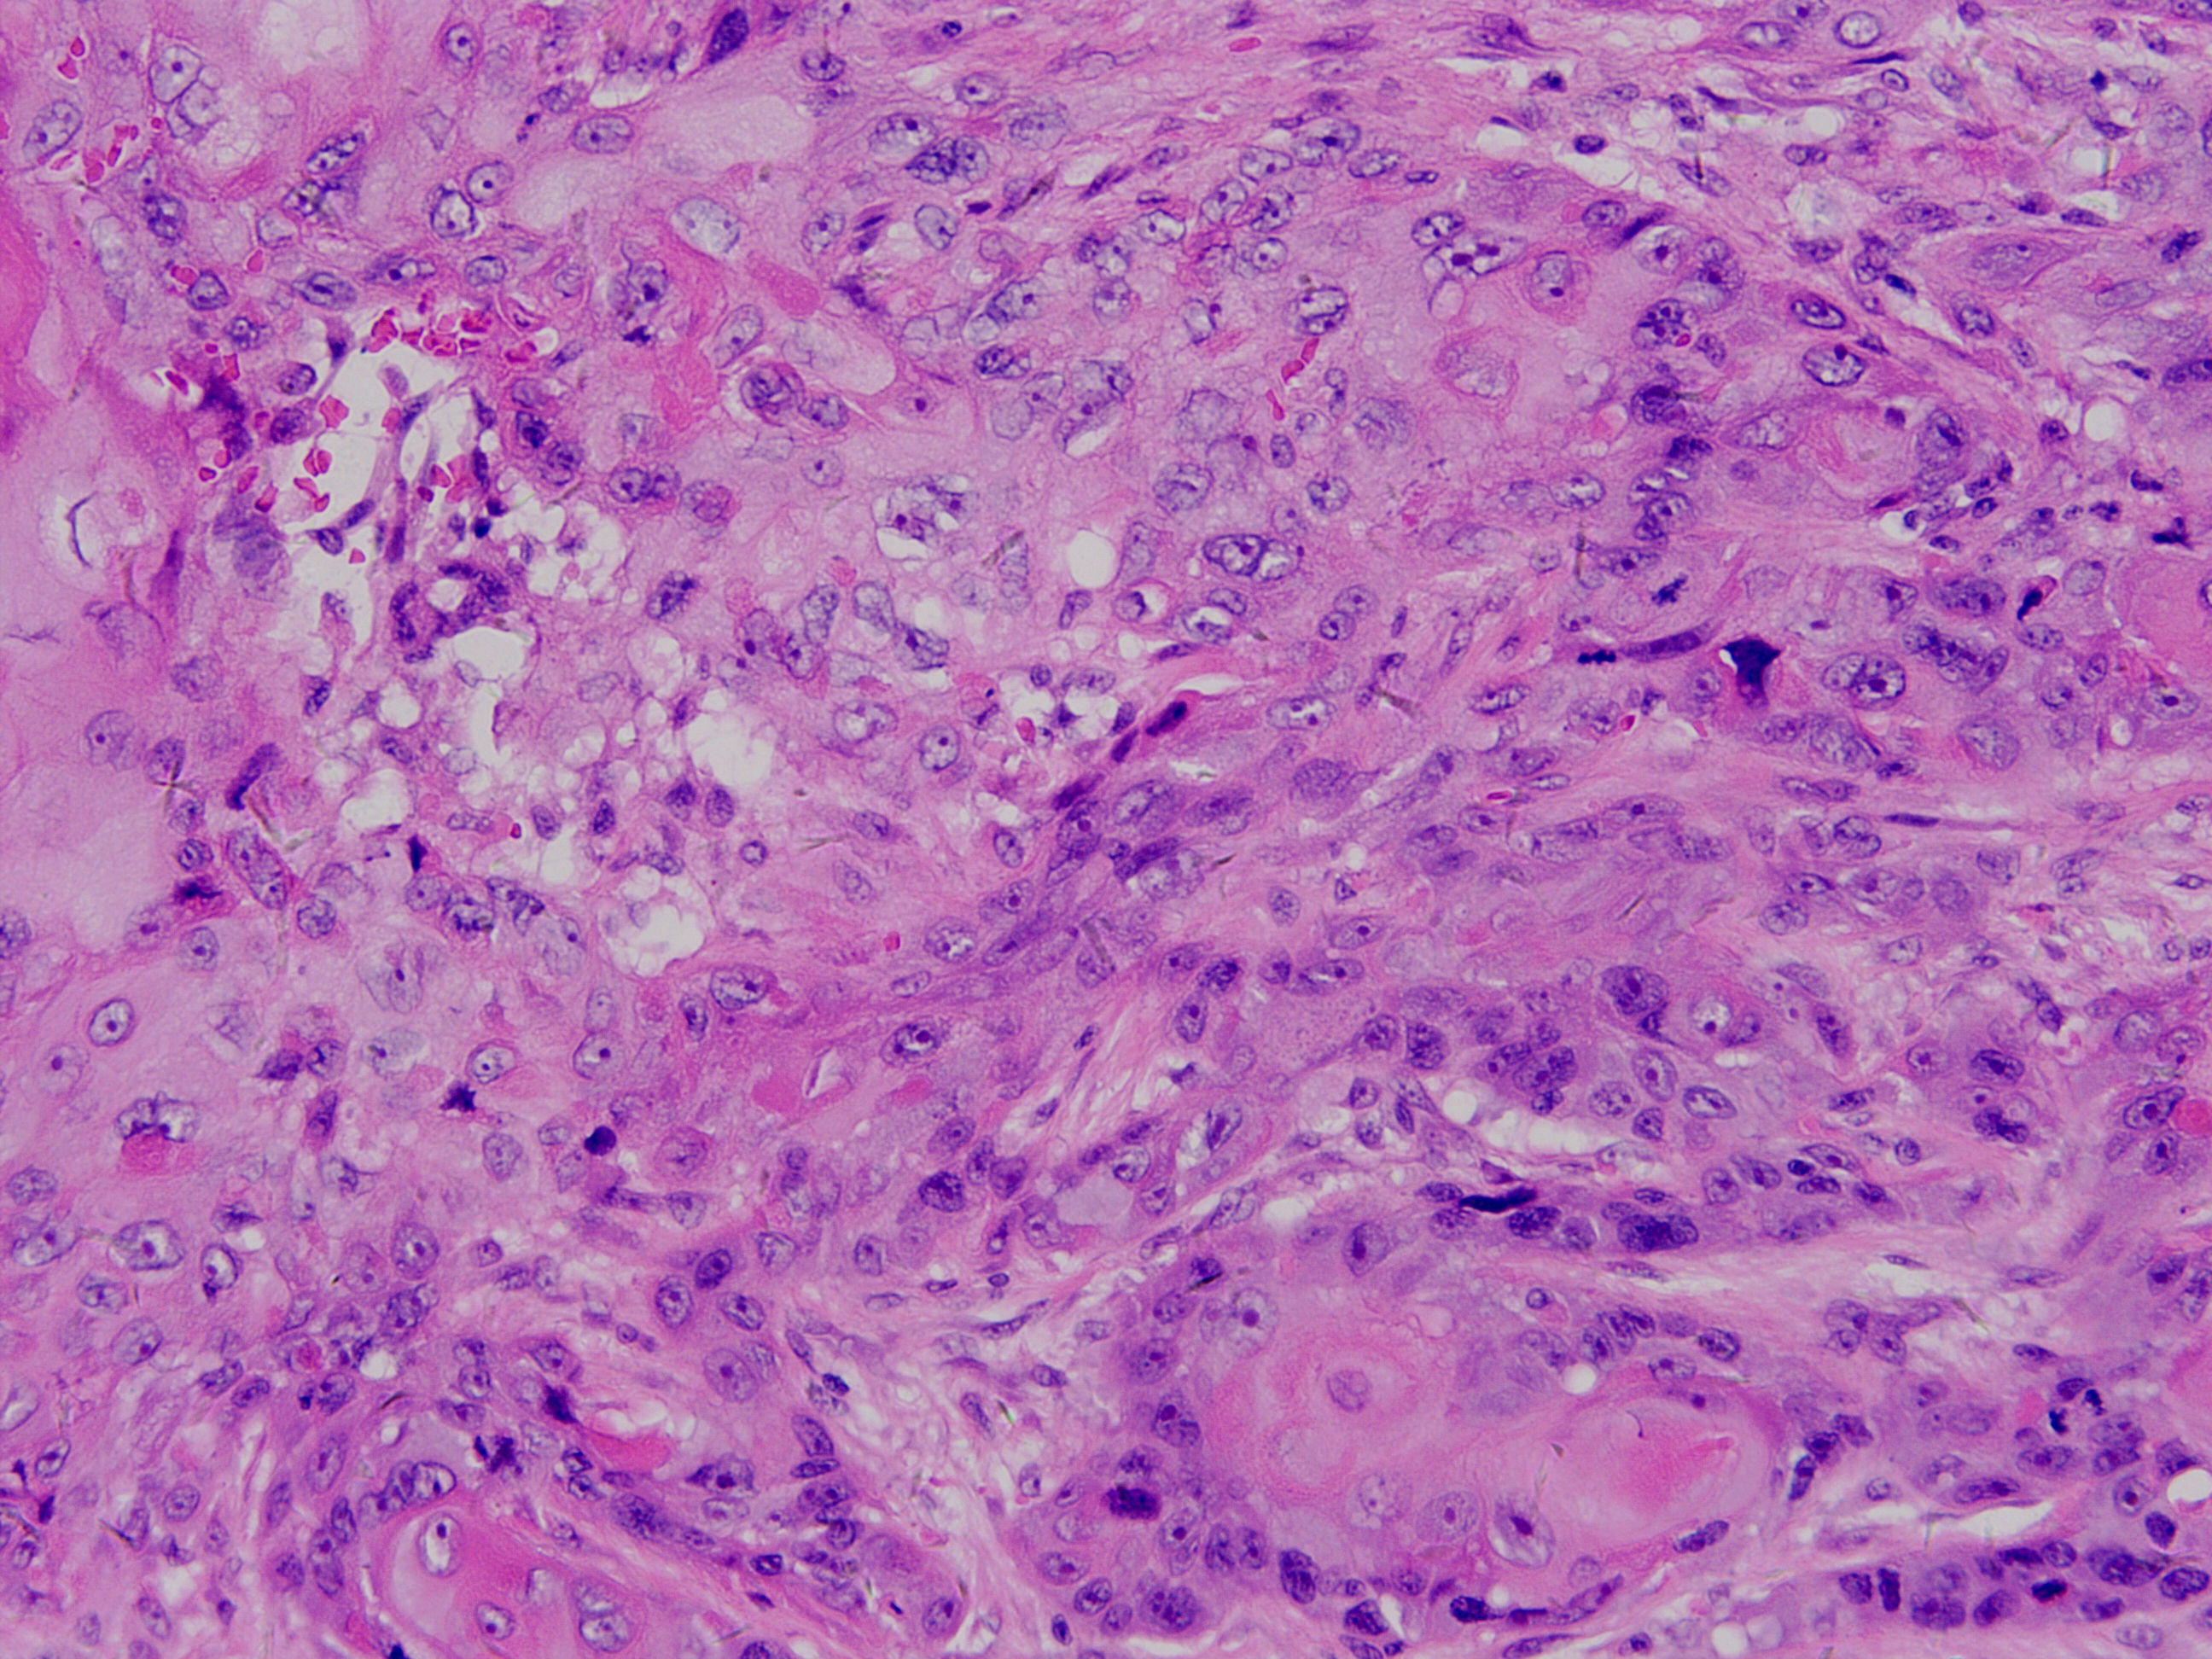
Figure 1. H&E, original magnification x200.
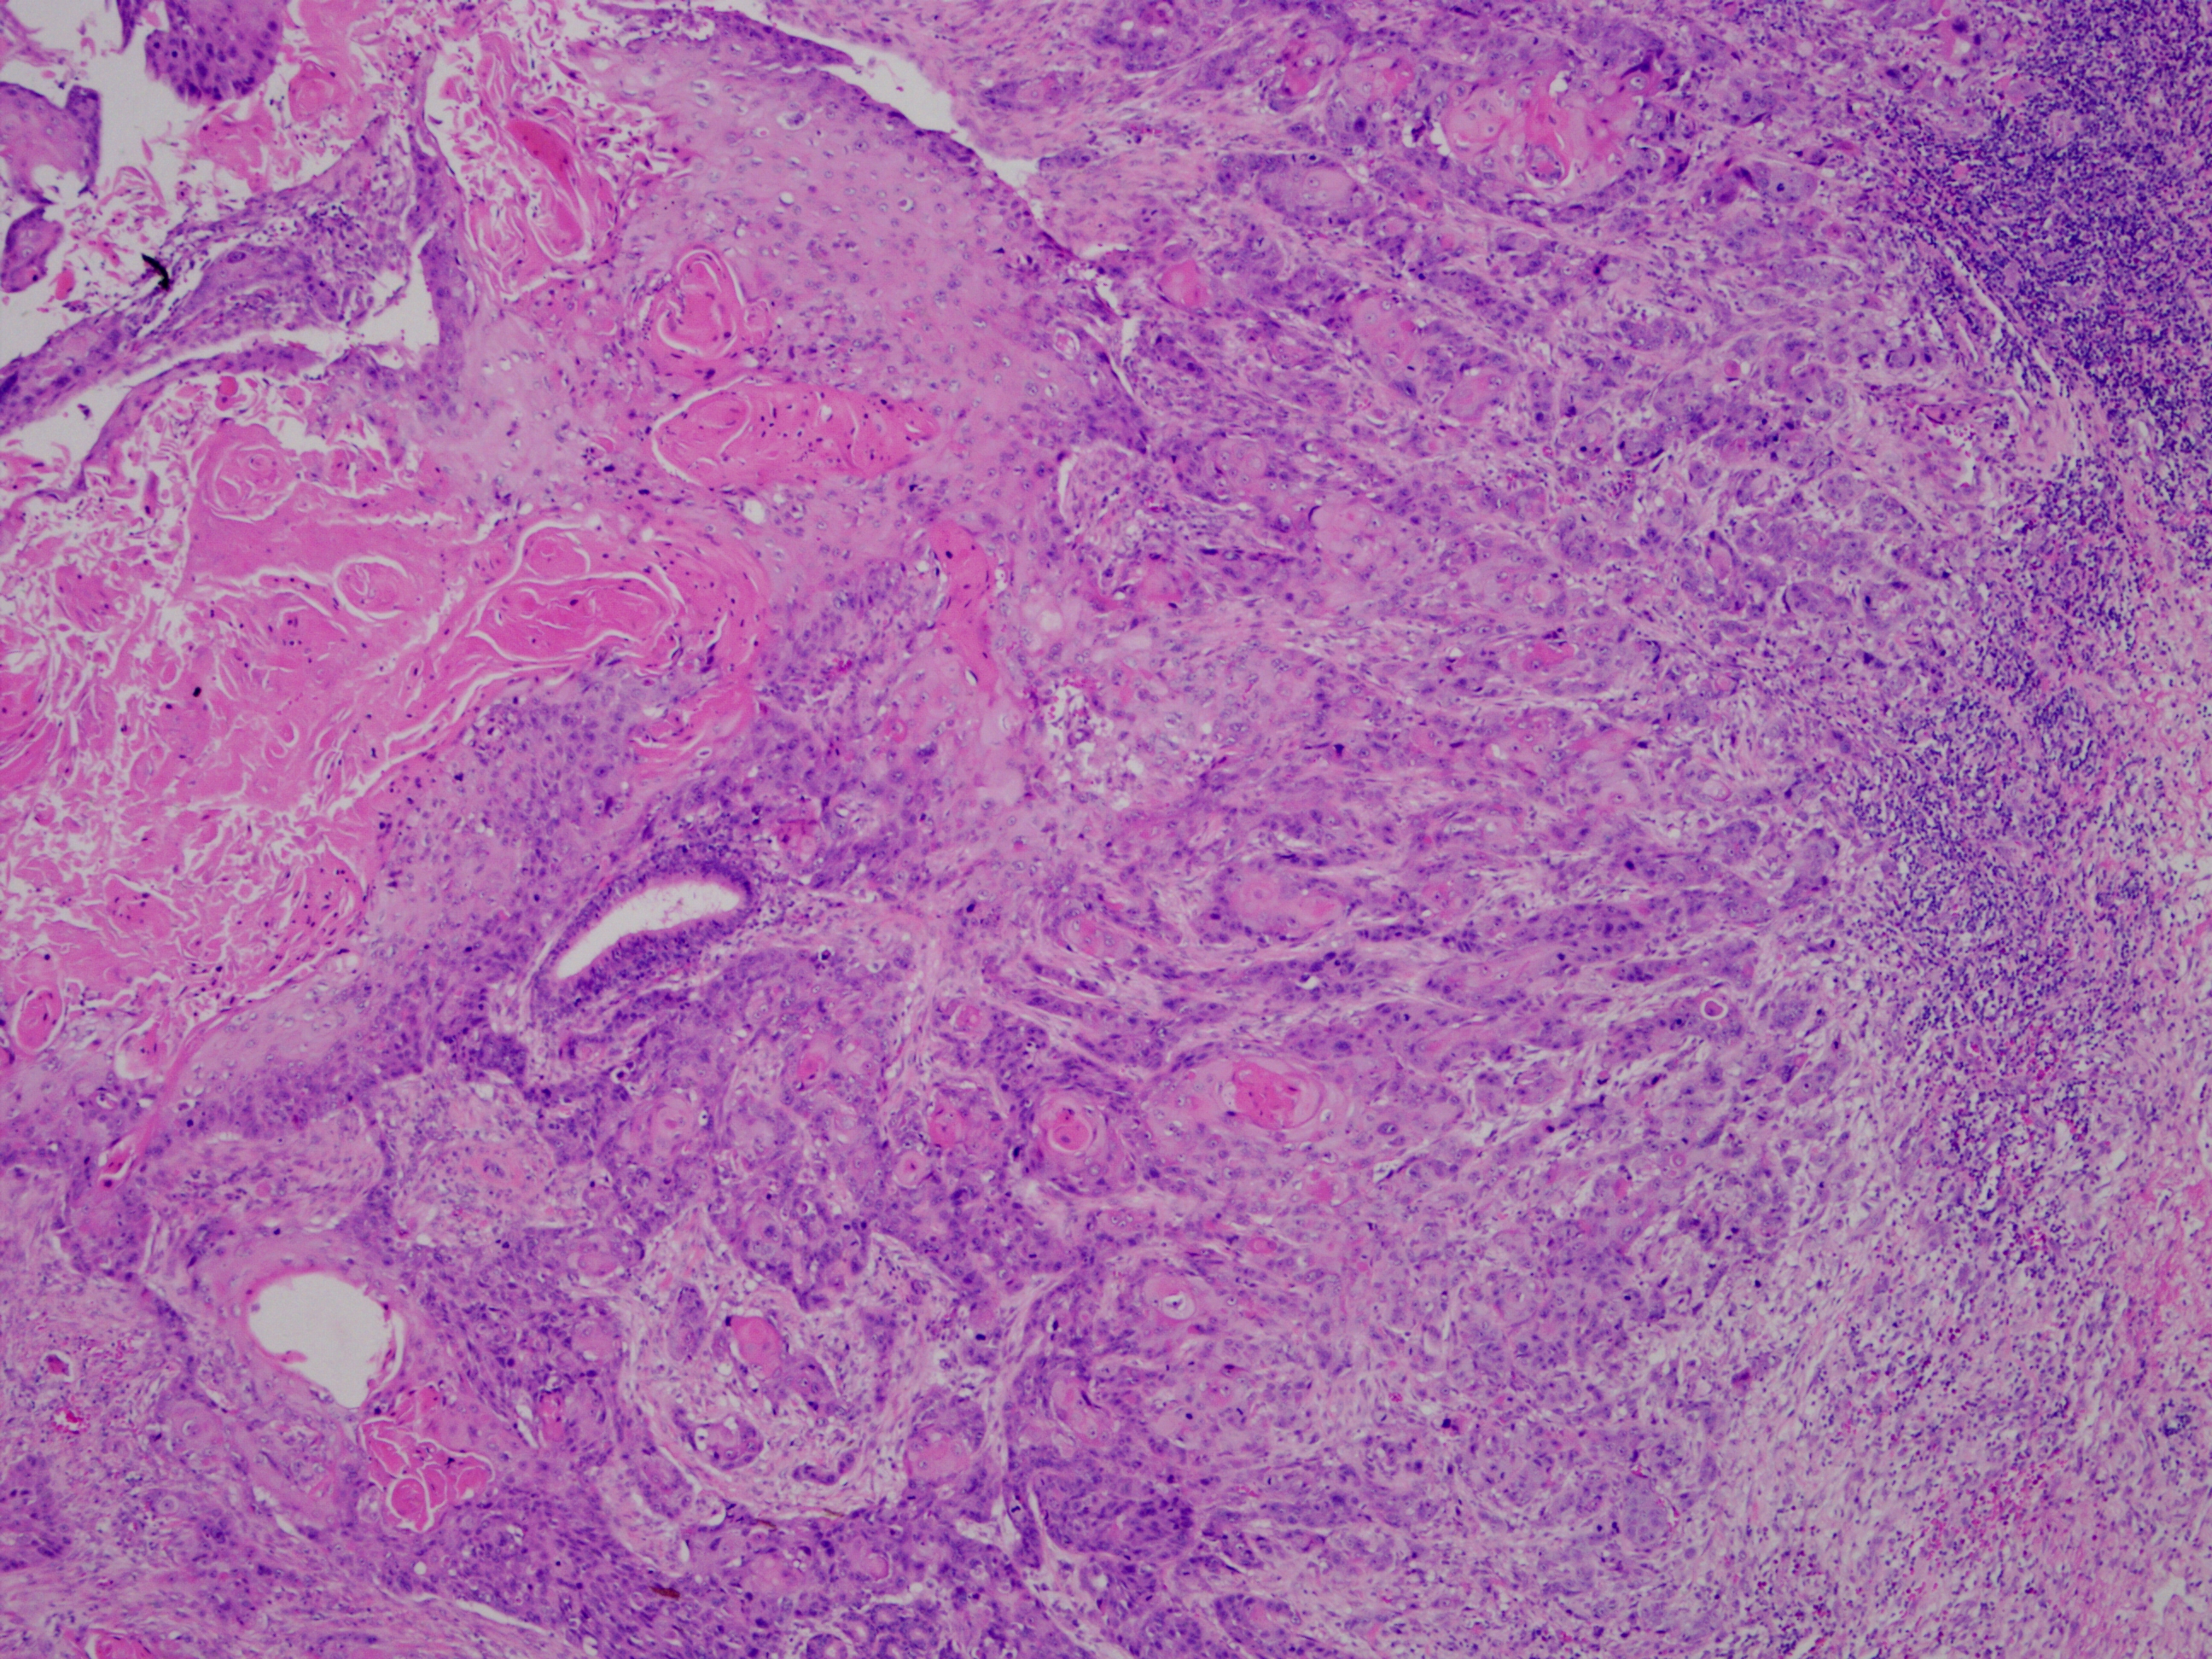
Figure 2. H&E, original magnification x40.
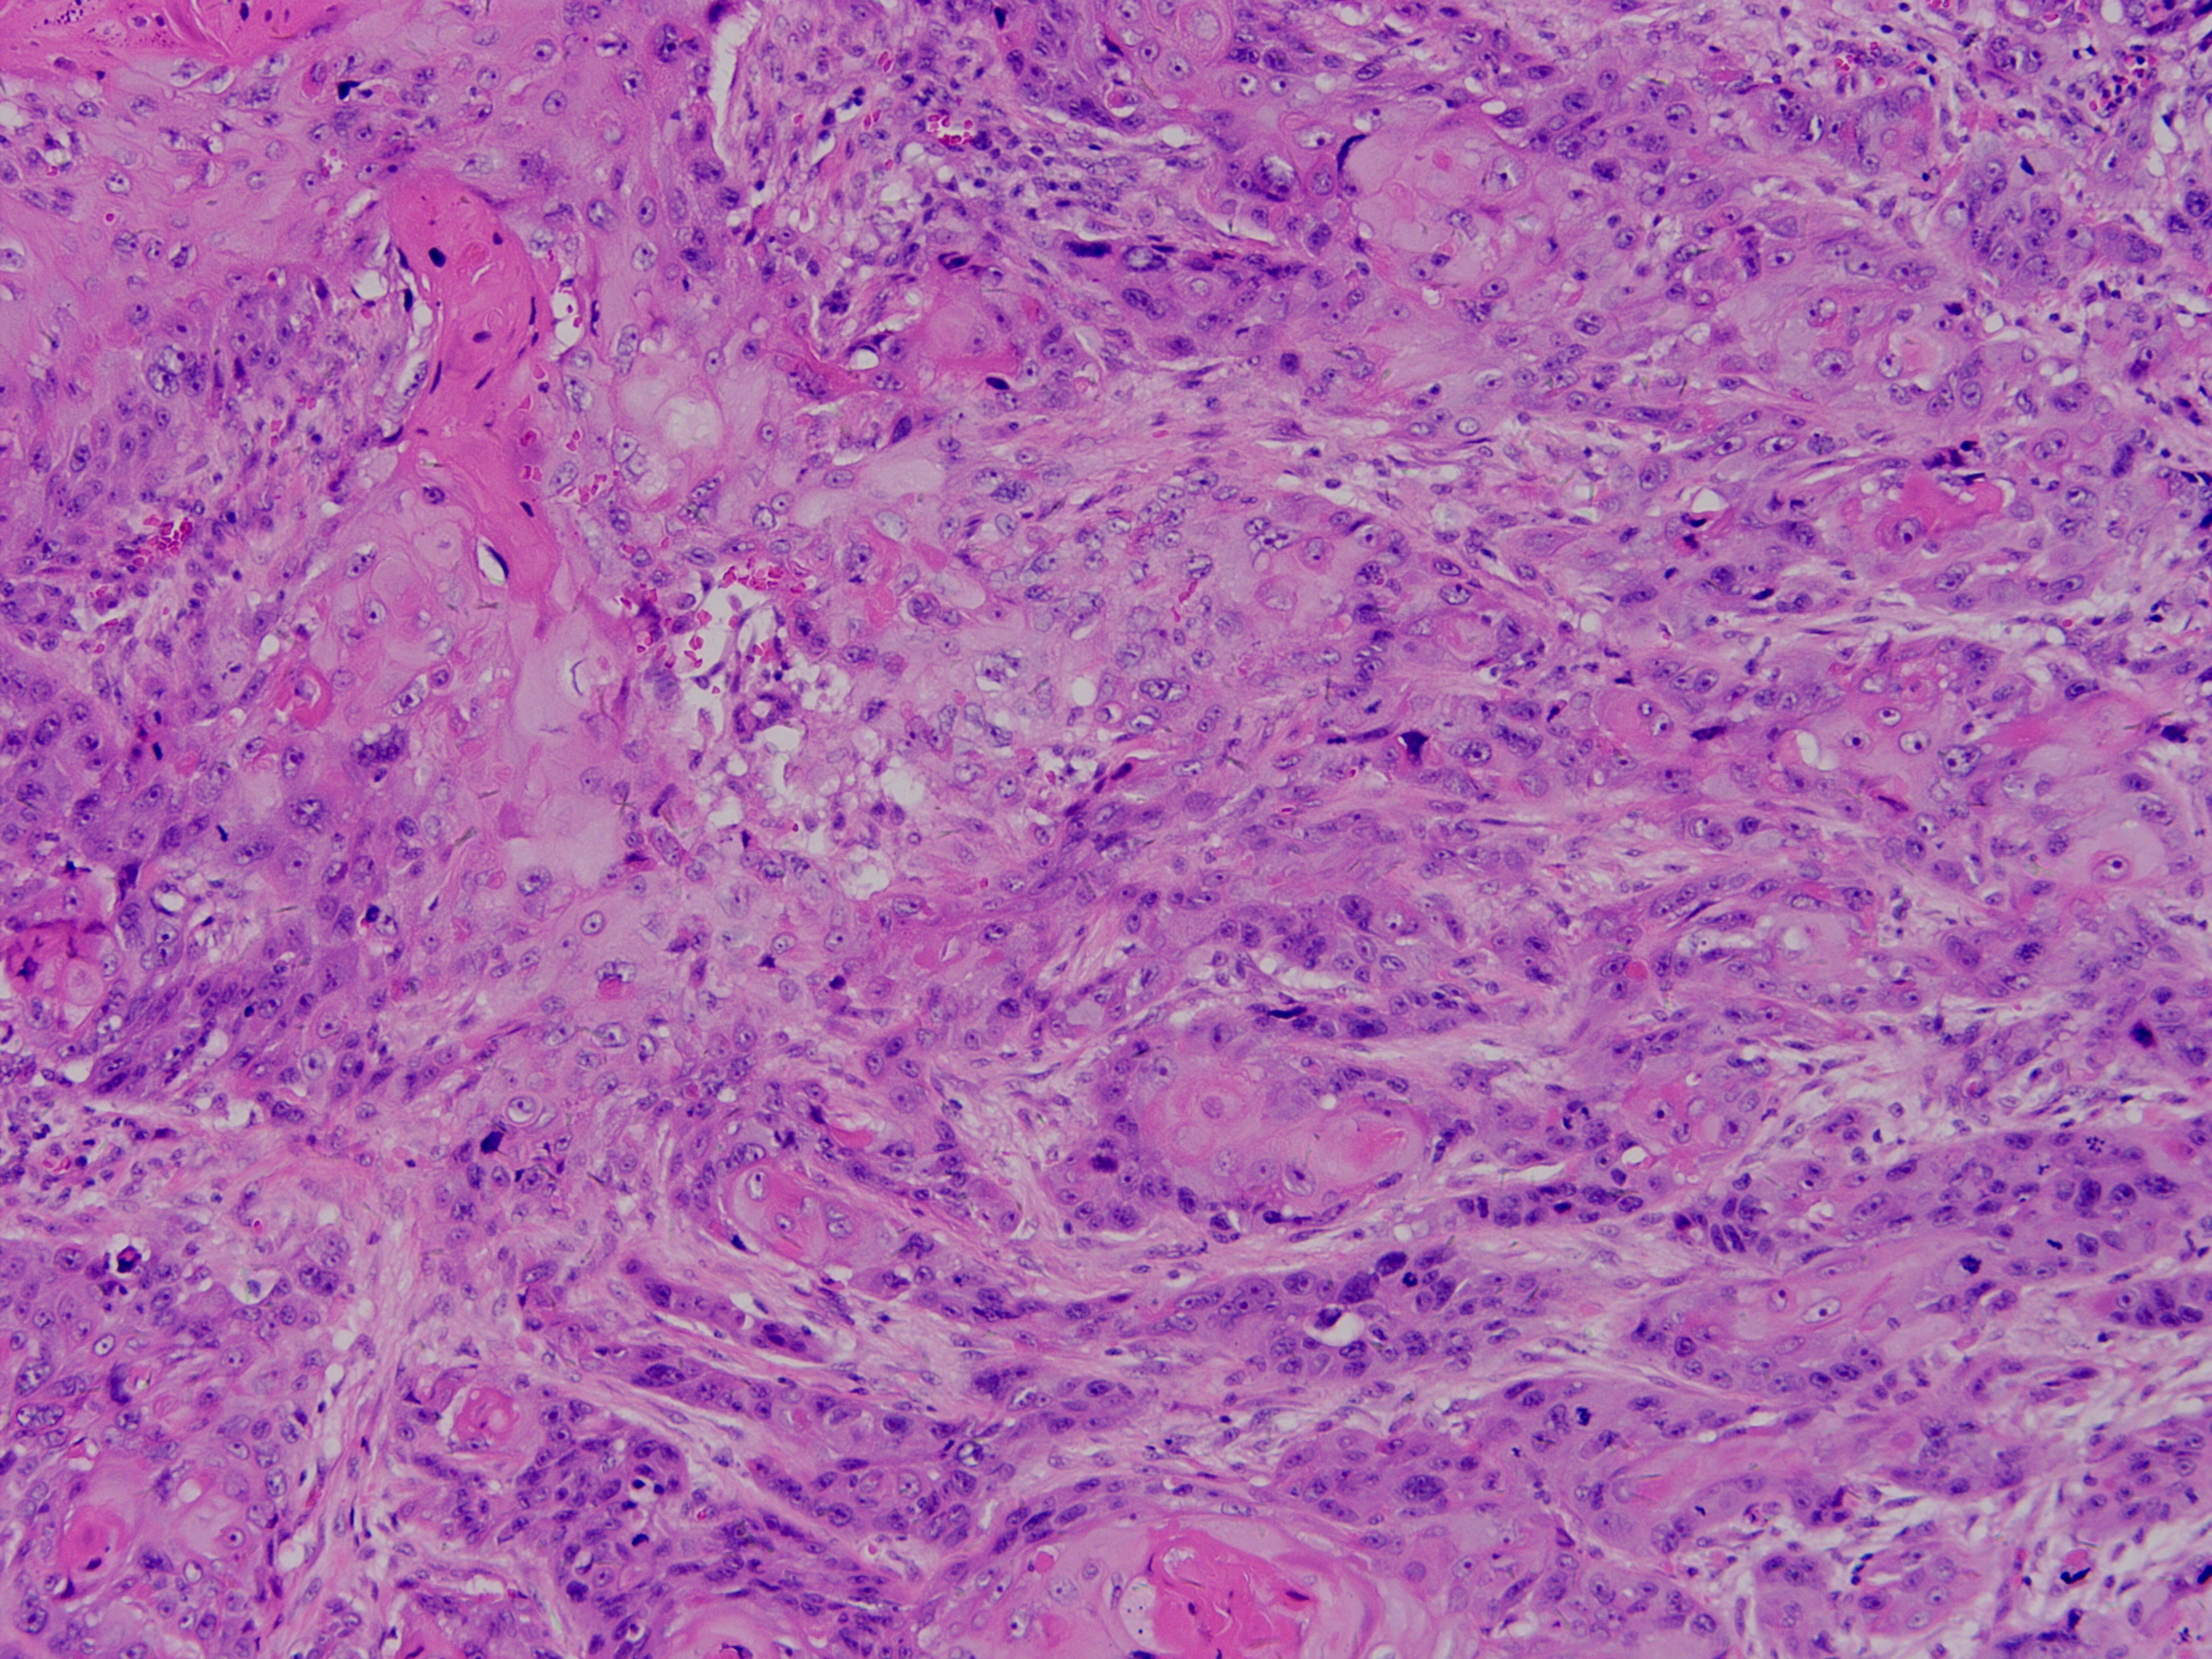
Figure 3. H&E, original magnification x100.
Light microscopy, hematoxylin and eosin stain, tissue from the floor of the mouth. In view is the tumor core.
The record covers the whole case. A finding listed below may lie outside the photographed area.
Pathology gave a diagnosis of moderately differentiated squamous cell carcinoma of the floor of the mouth. The record notes lymph node metastasis. No evidence of perineural invasion or intravascular tumor emboli is recorded. The surgical margin was negative.